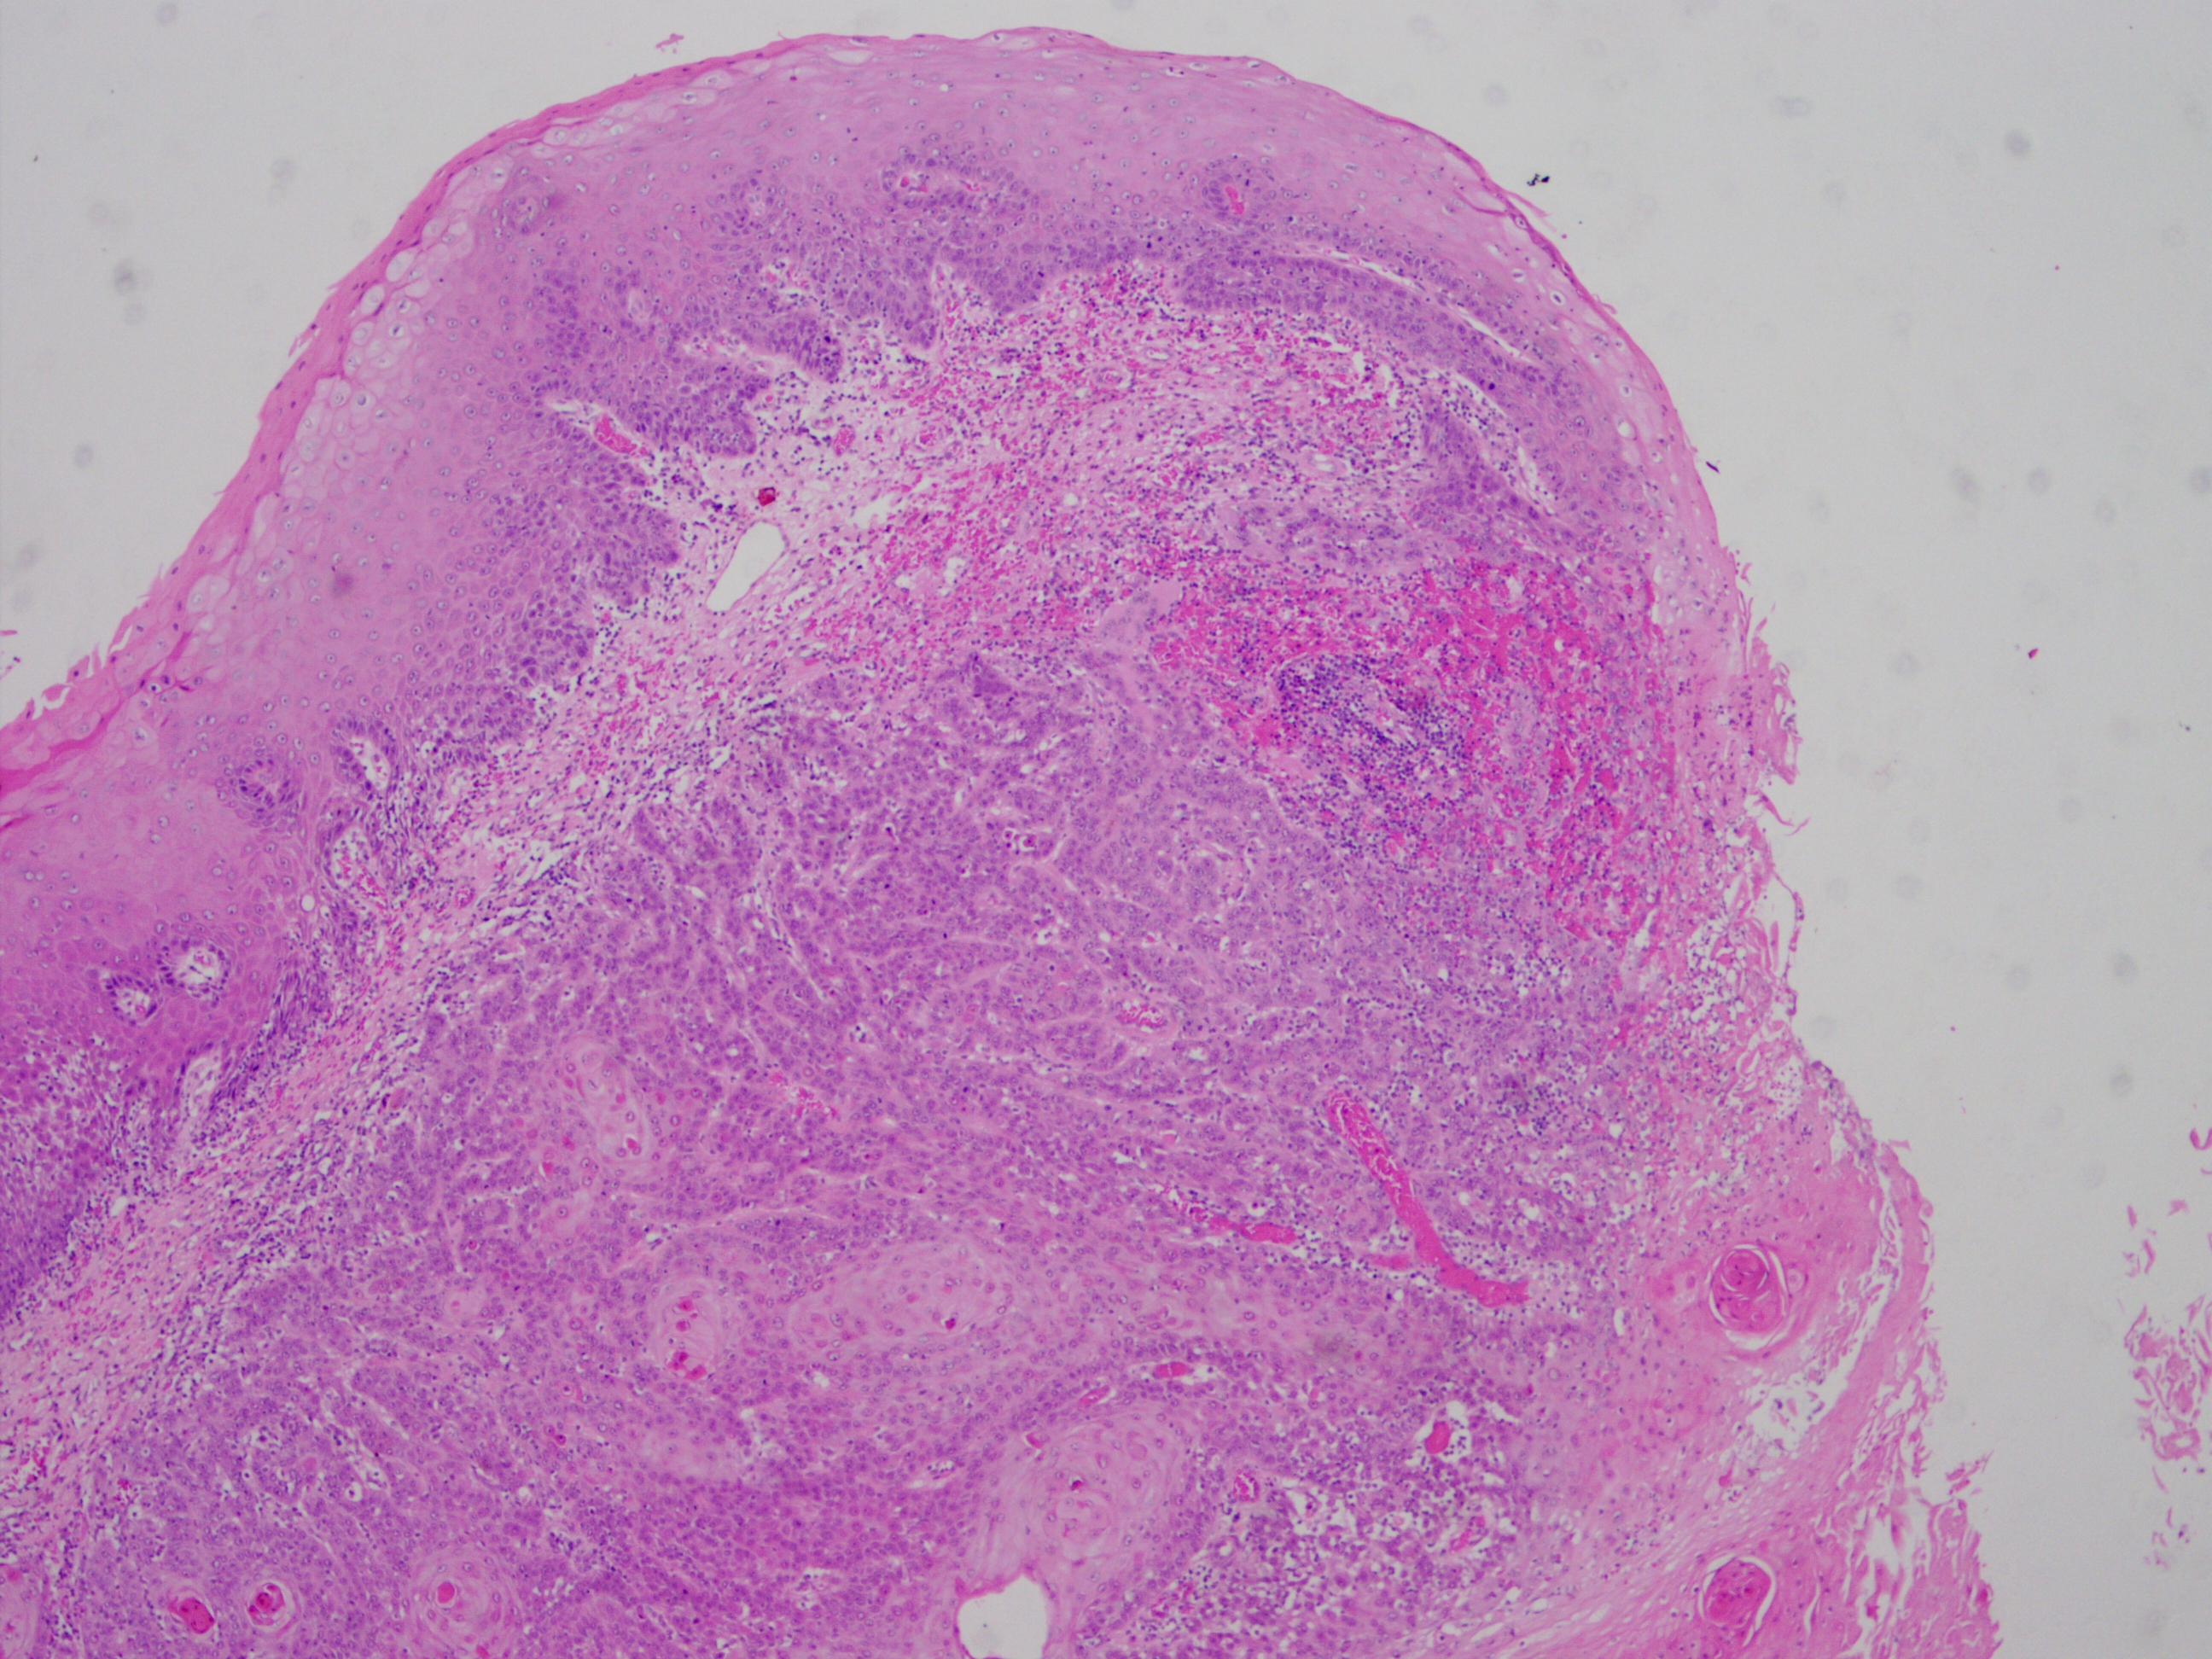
Image 1: H&E stain, ×40.
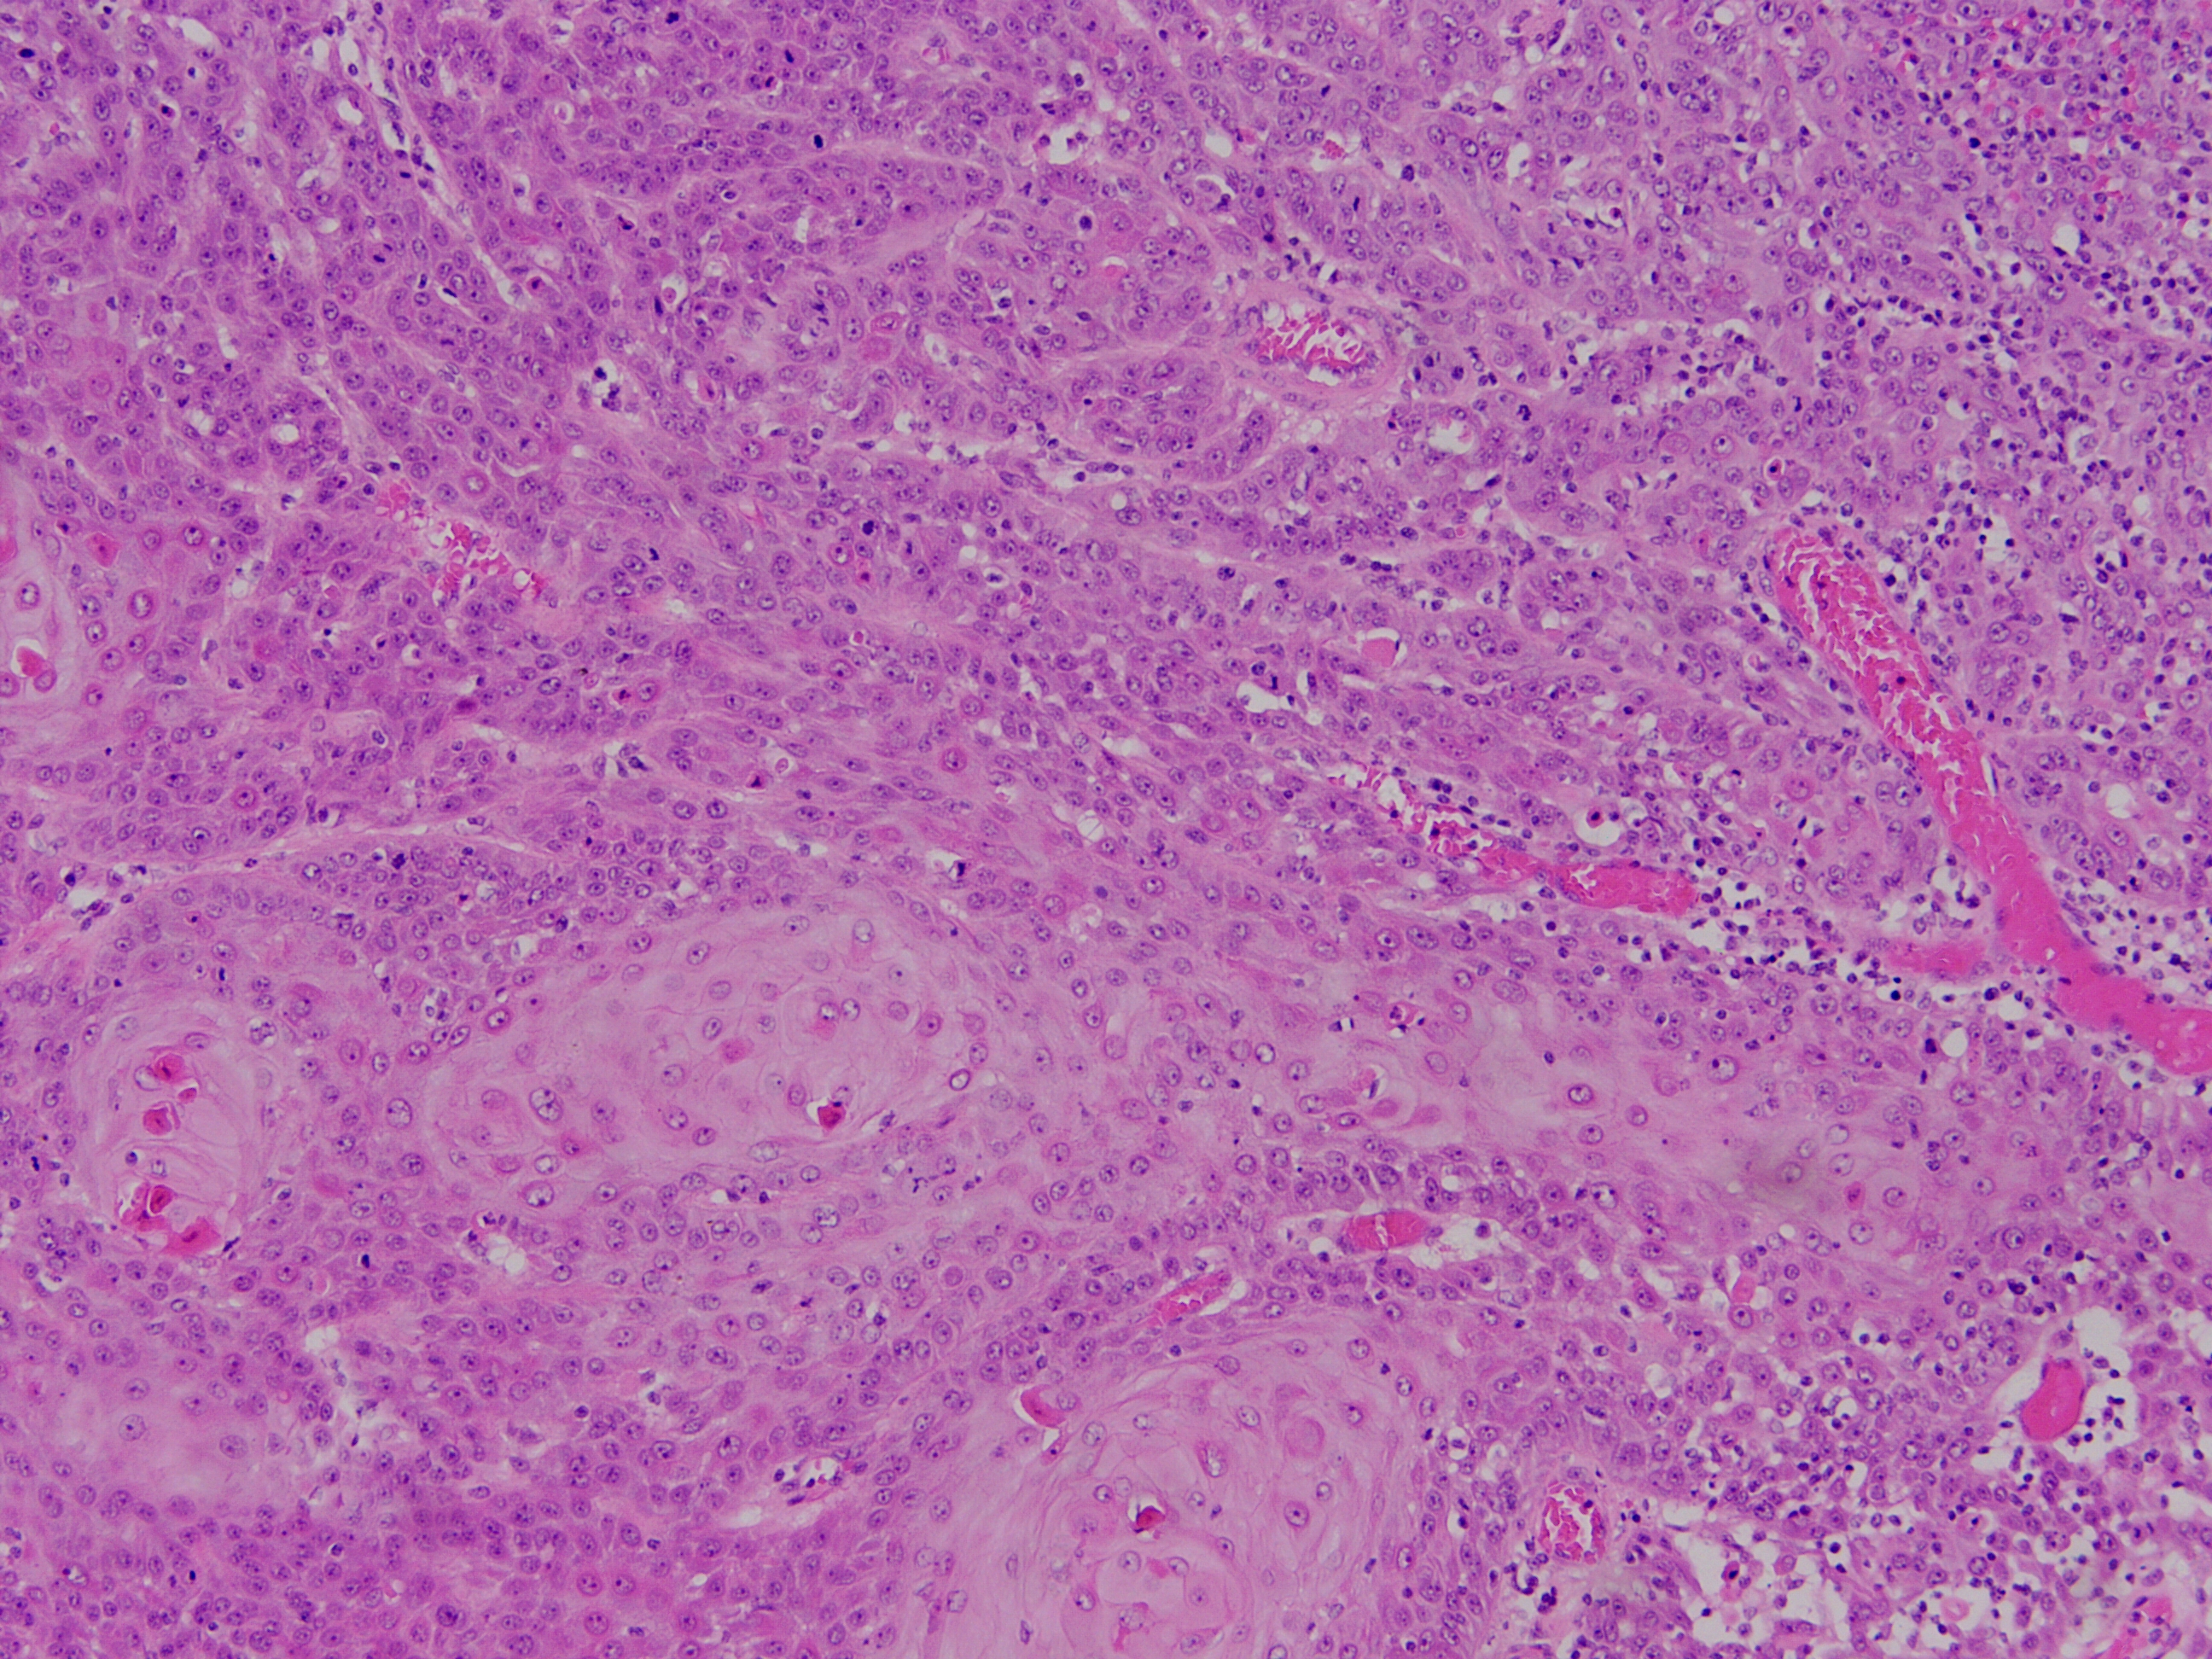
Image 2: H&E stain, ×100.
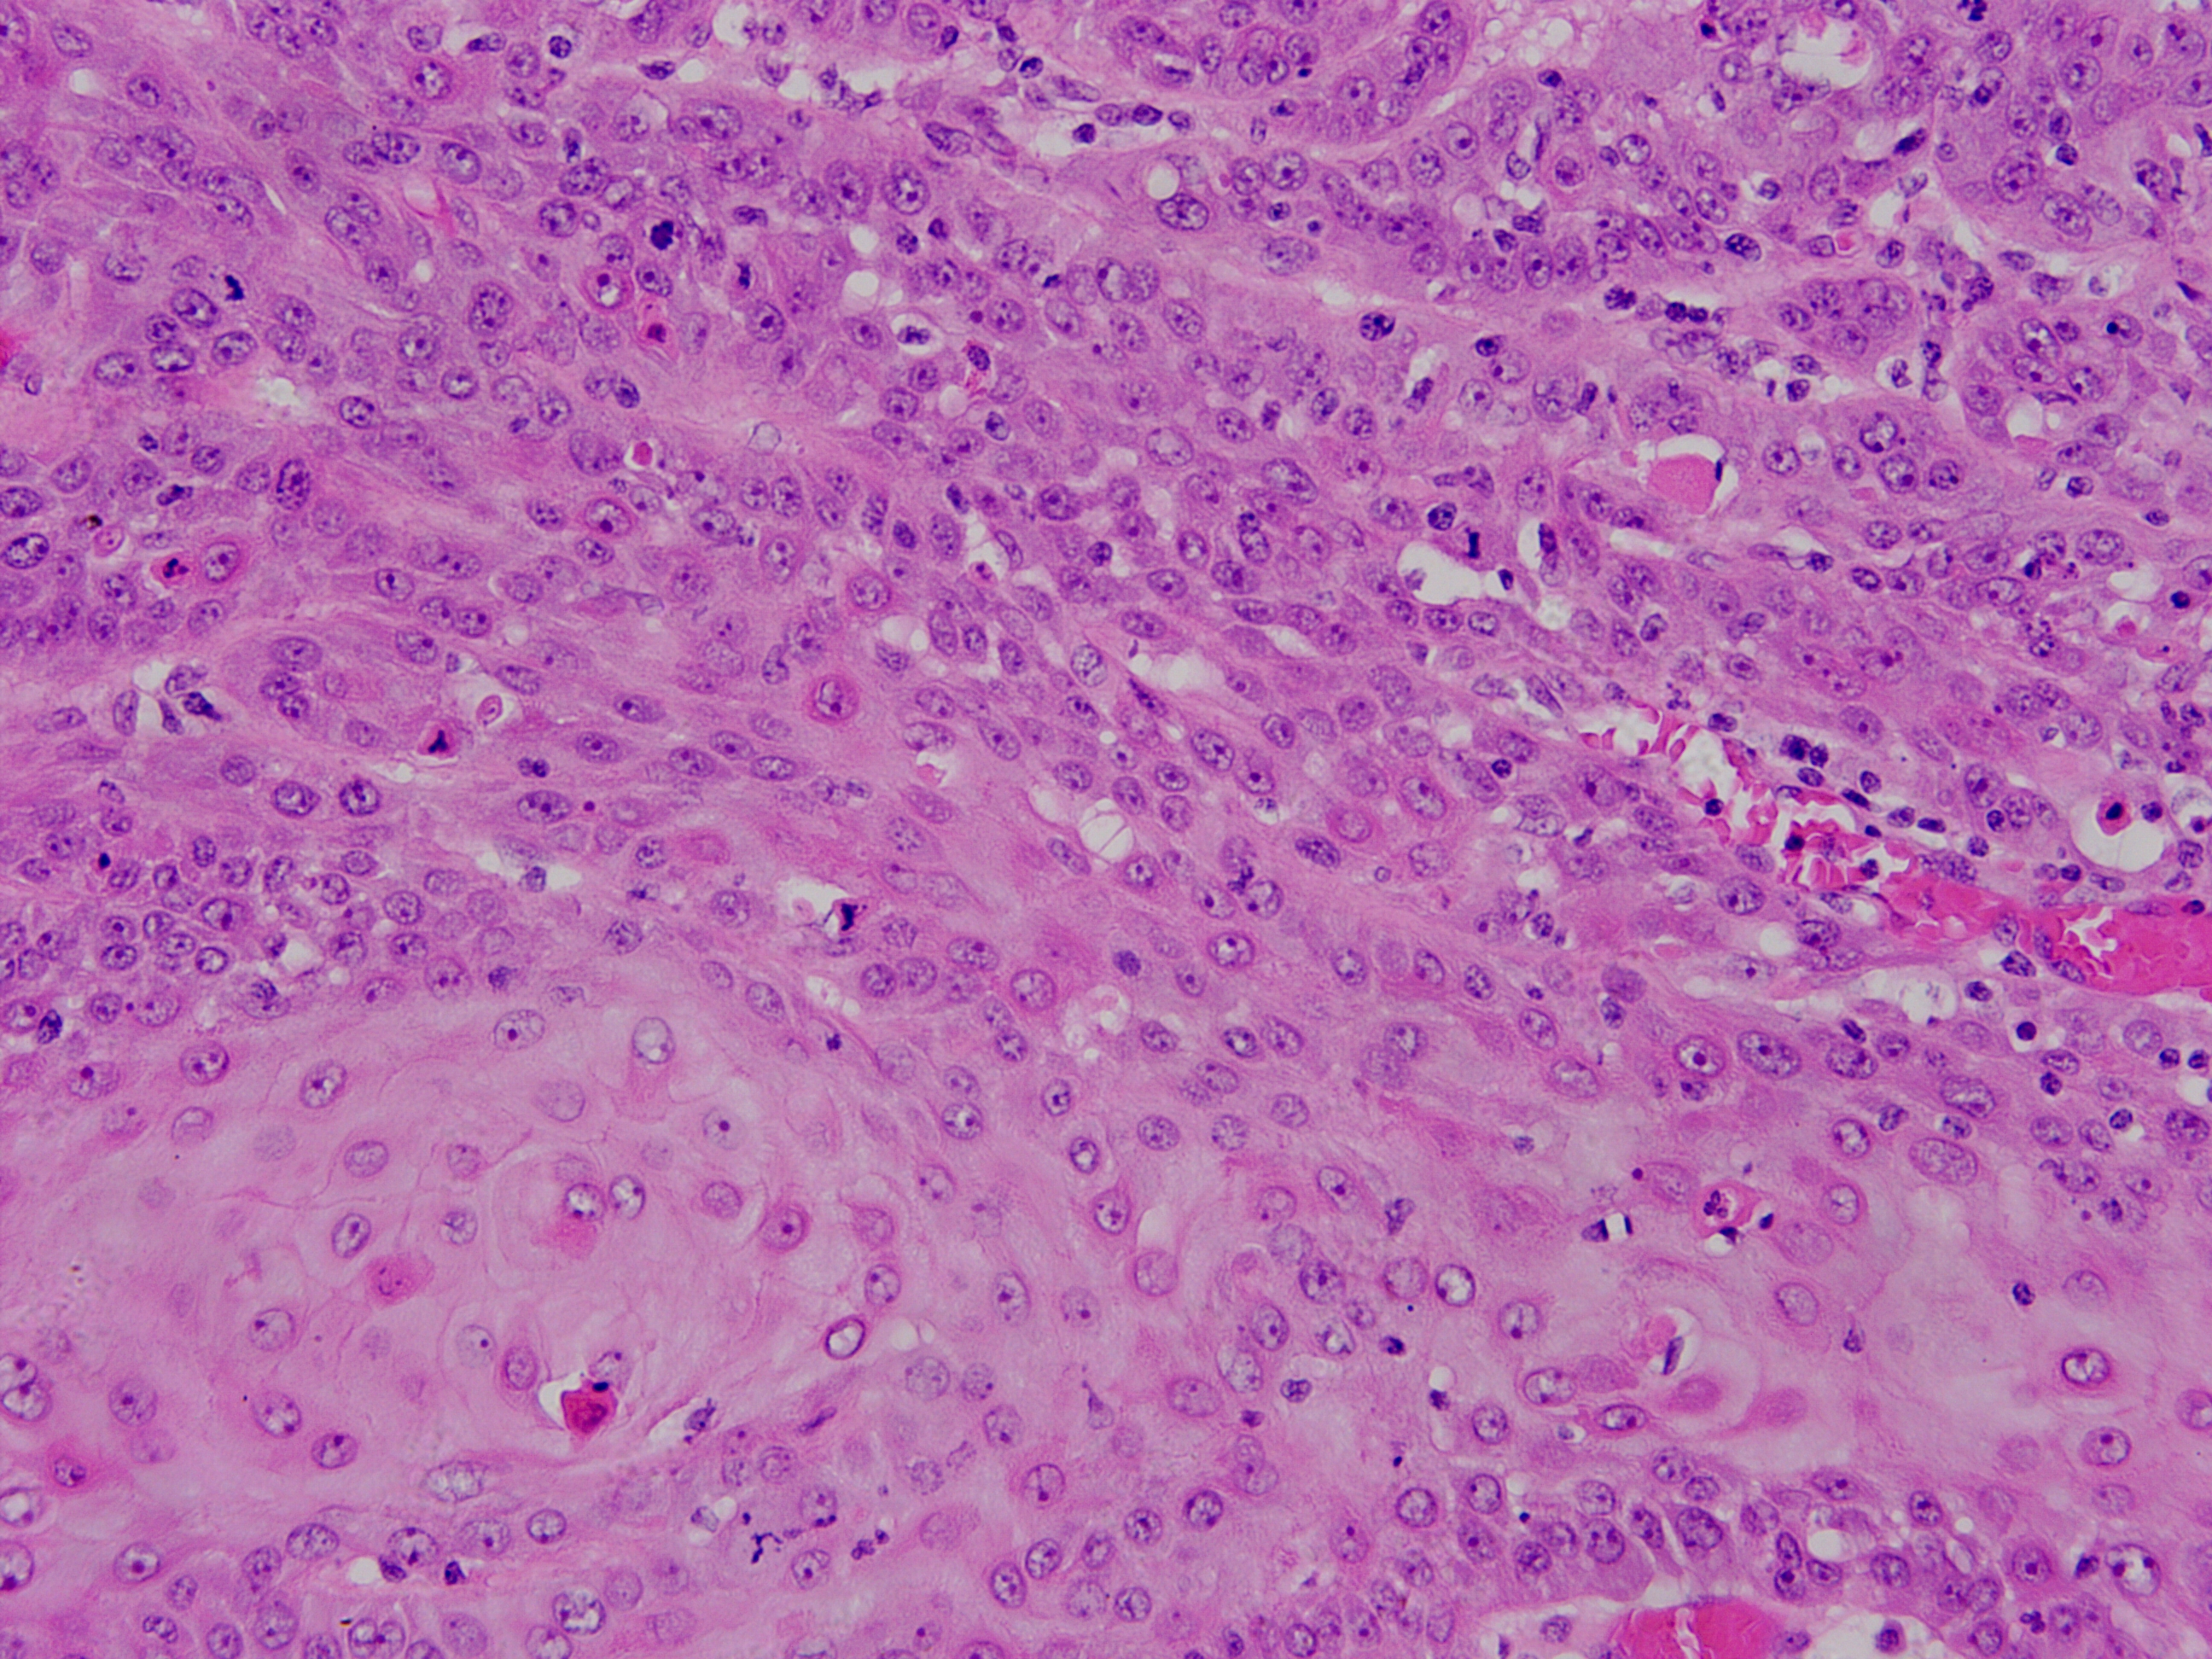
Image 3: H&E stain, ×200.
Light microscopy, hematoxylin and eosin stain, tissue from the oropharynx or palate. In view is the lesion.
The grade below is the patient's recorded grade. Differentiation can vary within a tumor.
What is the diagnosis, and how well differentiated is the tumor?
Moderately differentiated squamous cell carcinoma of the oropharynx or palate.